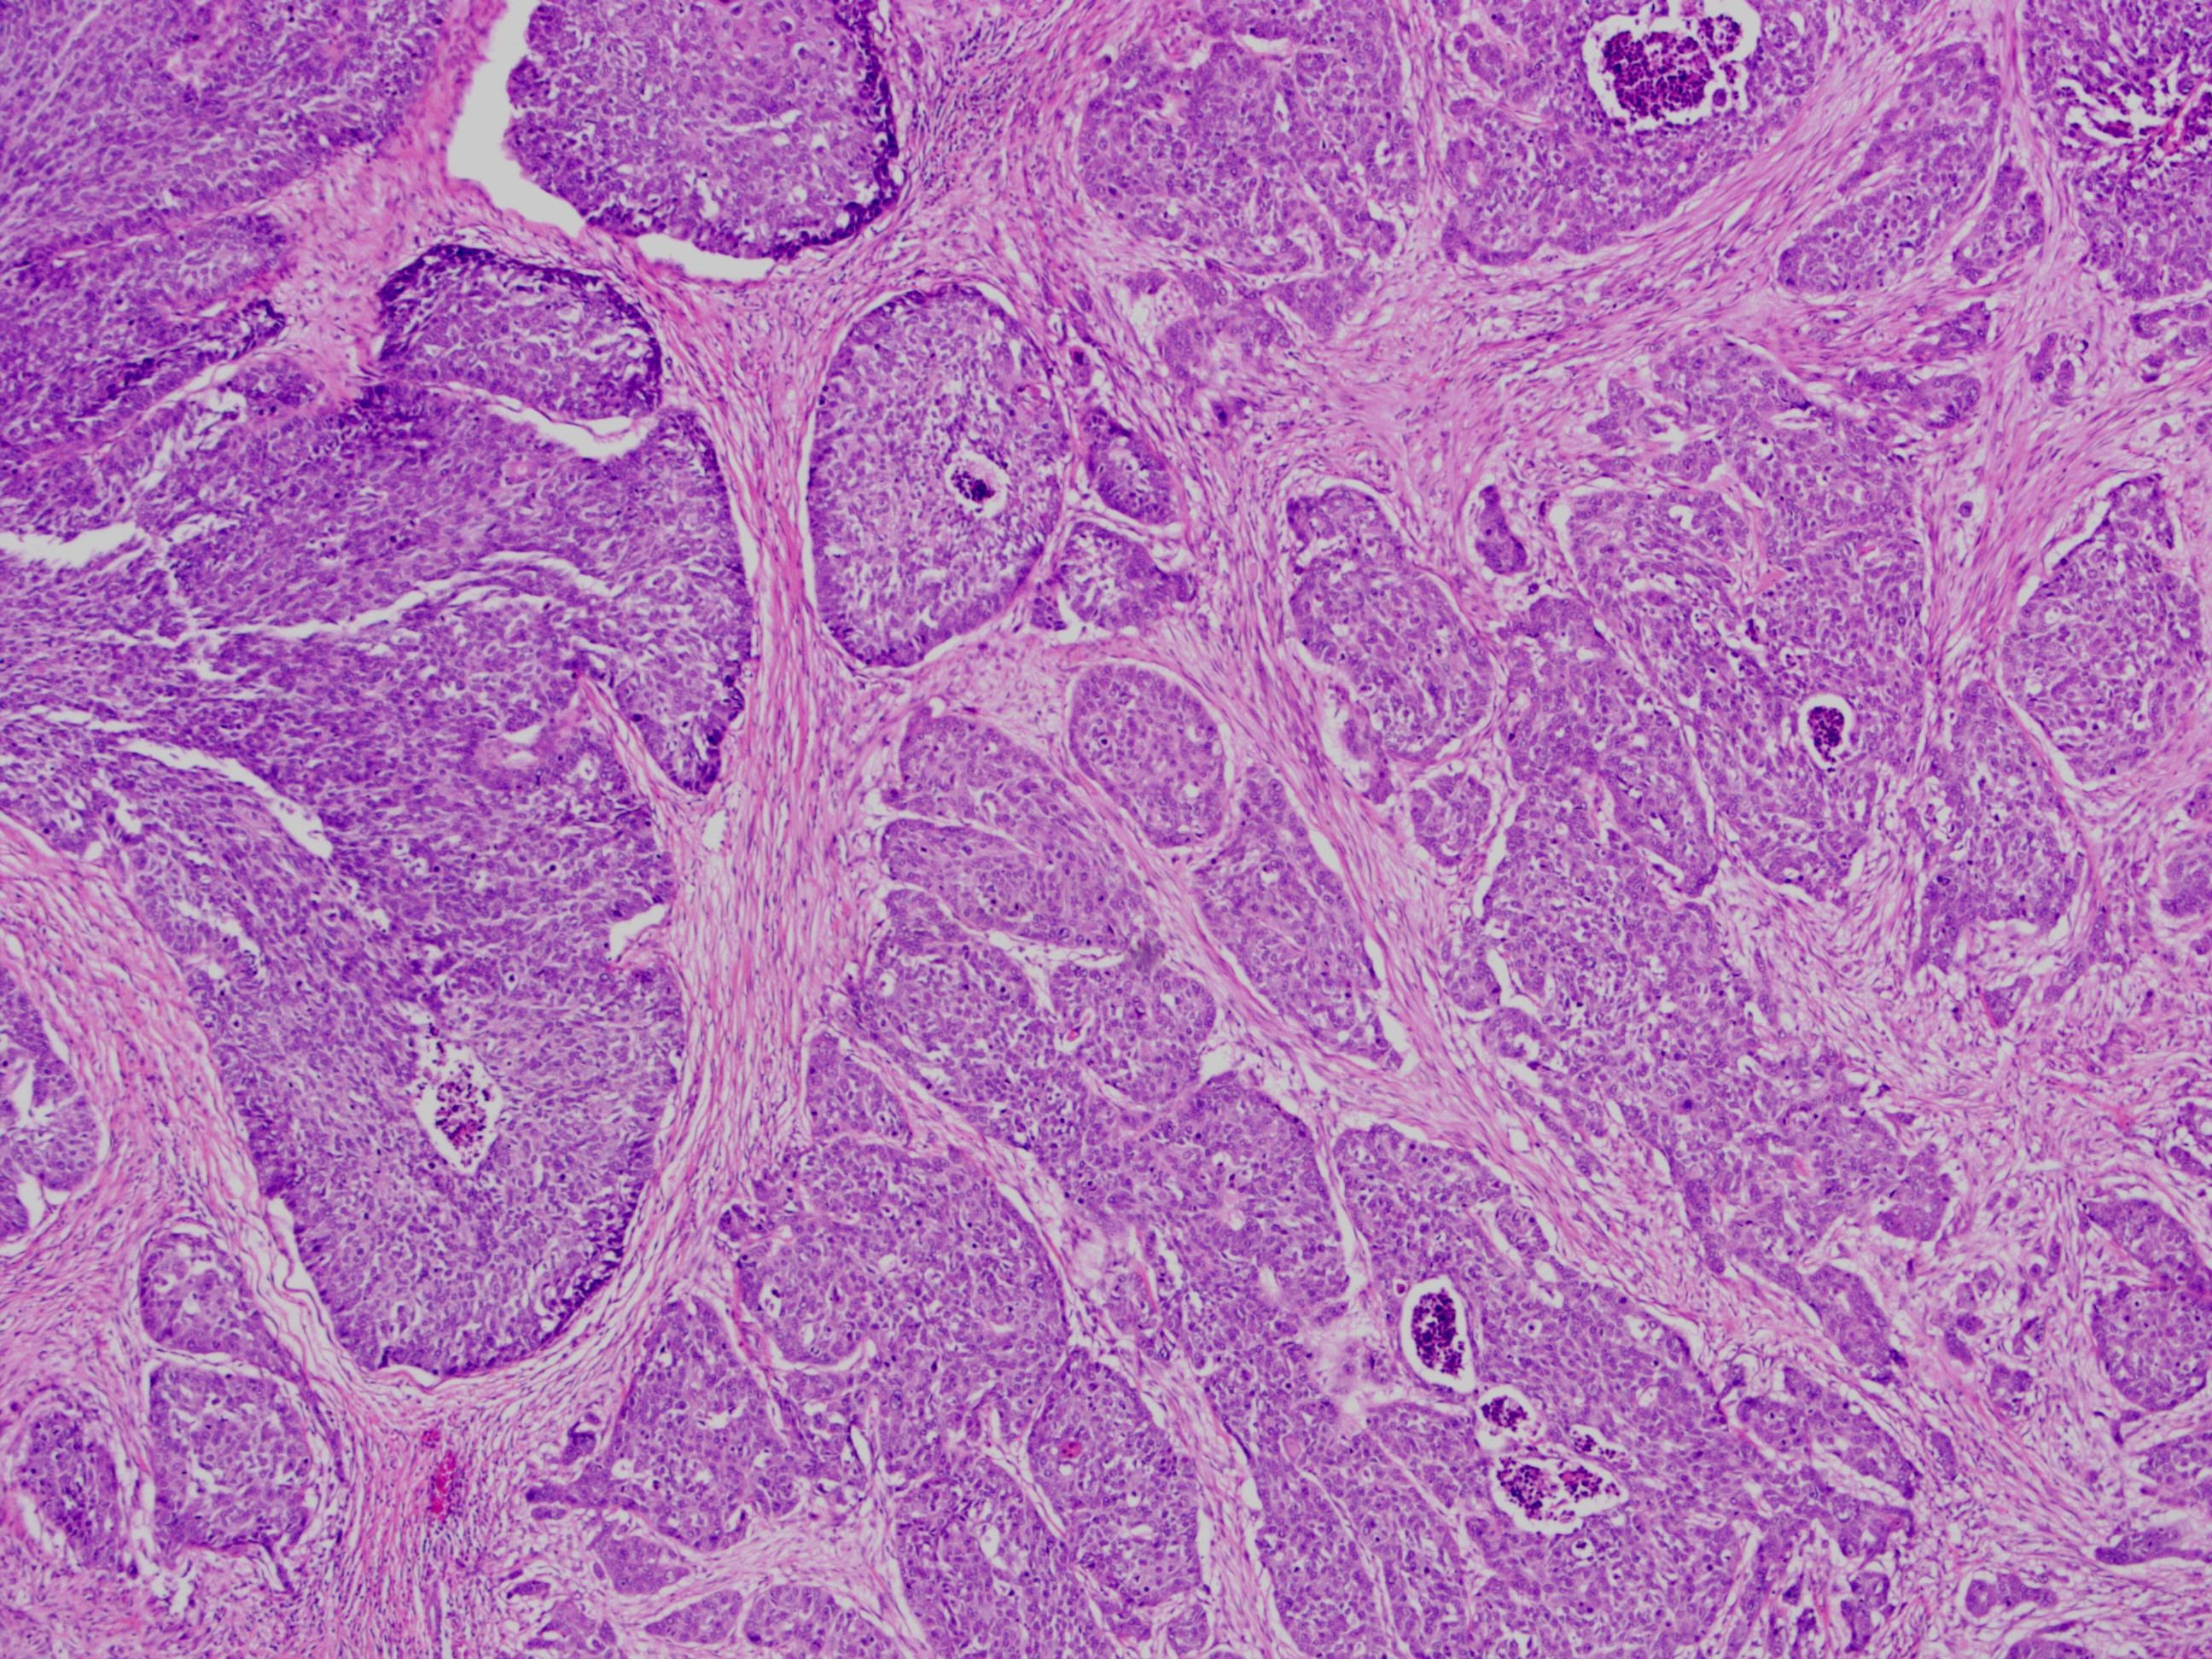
View 1: 4× objective.
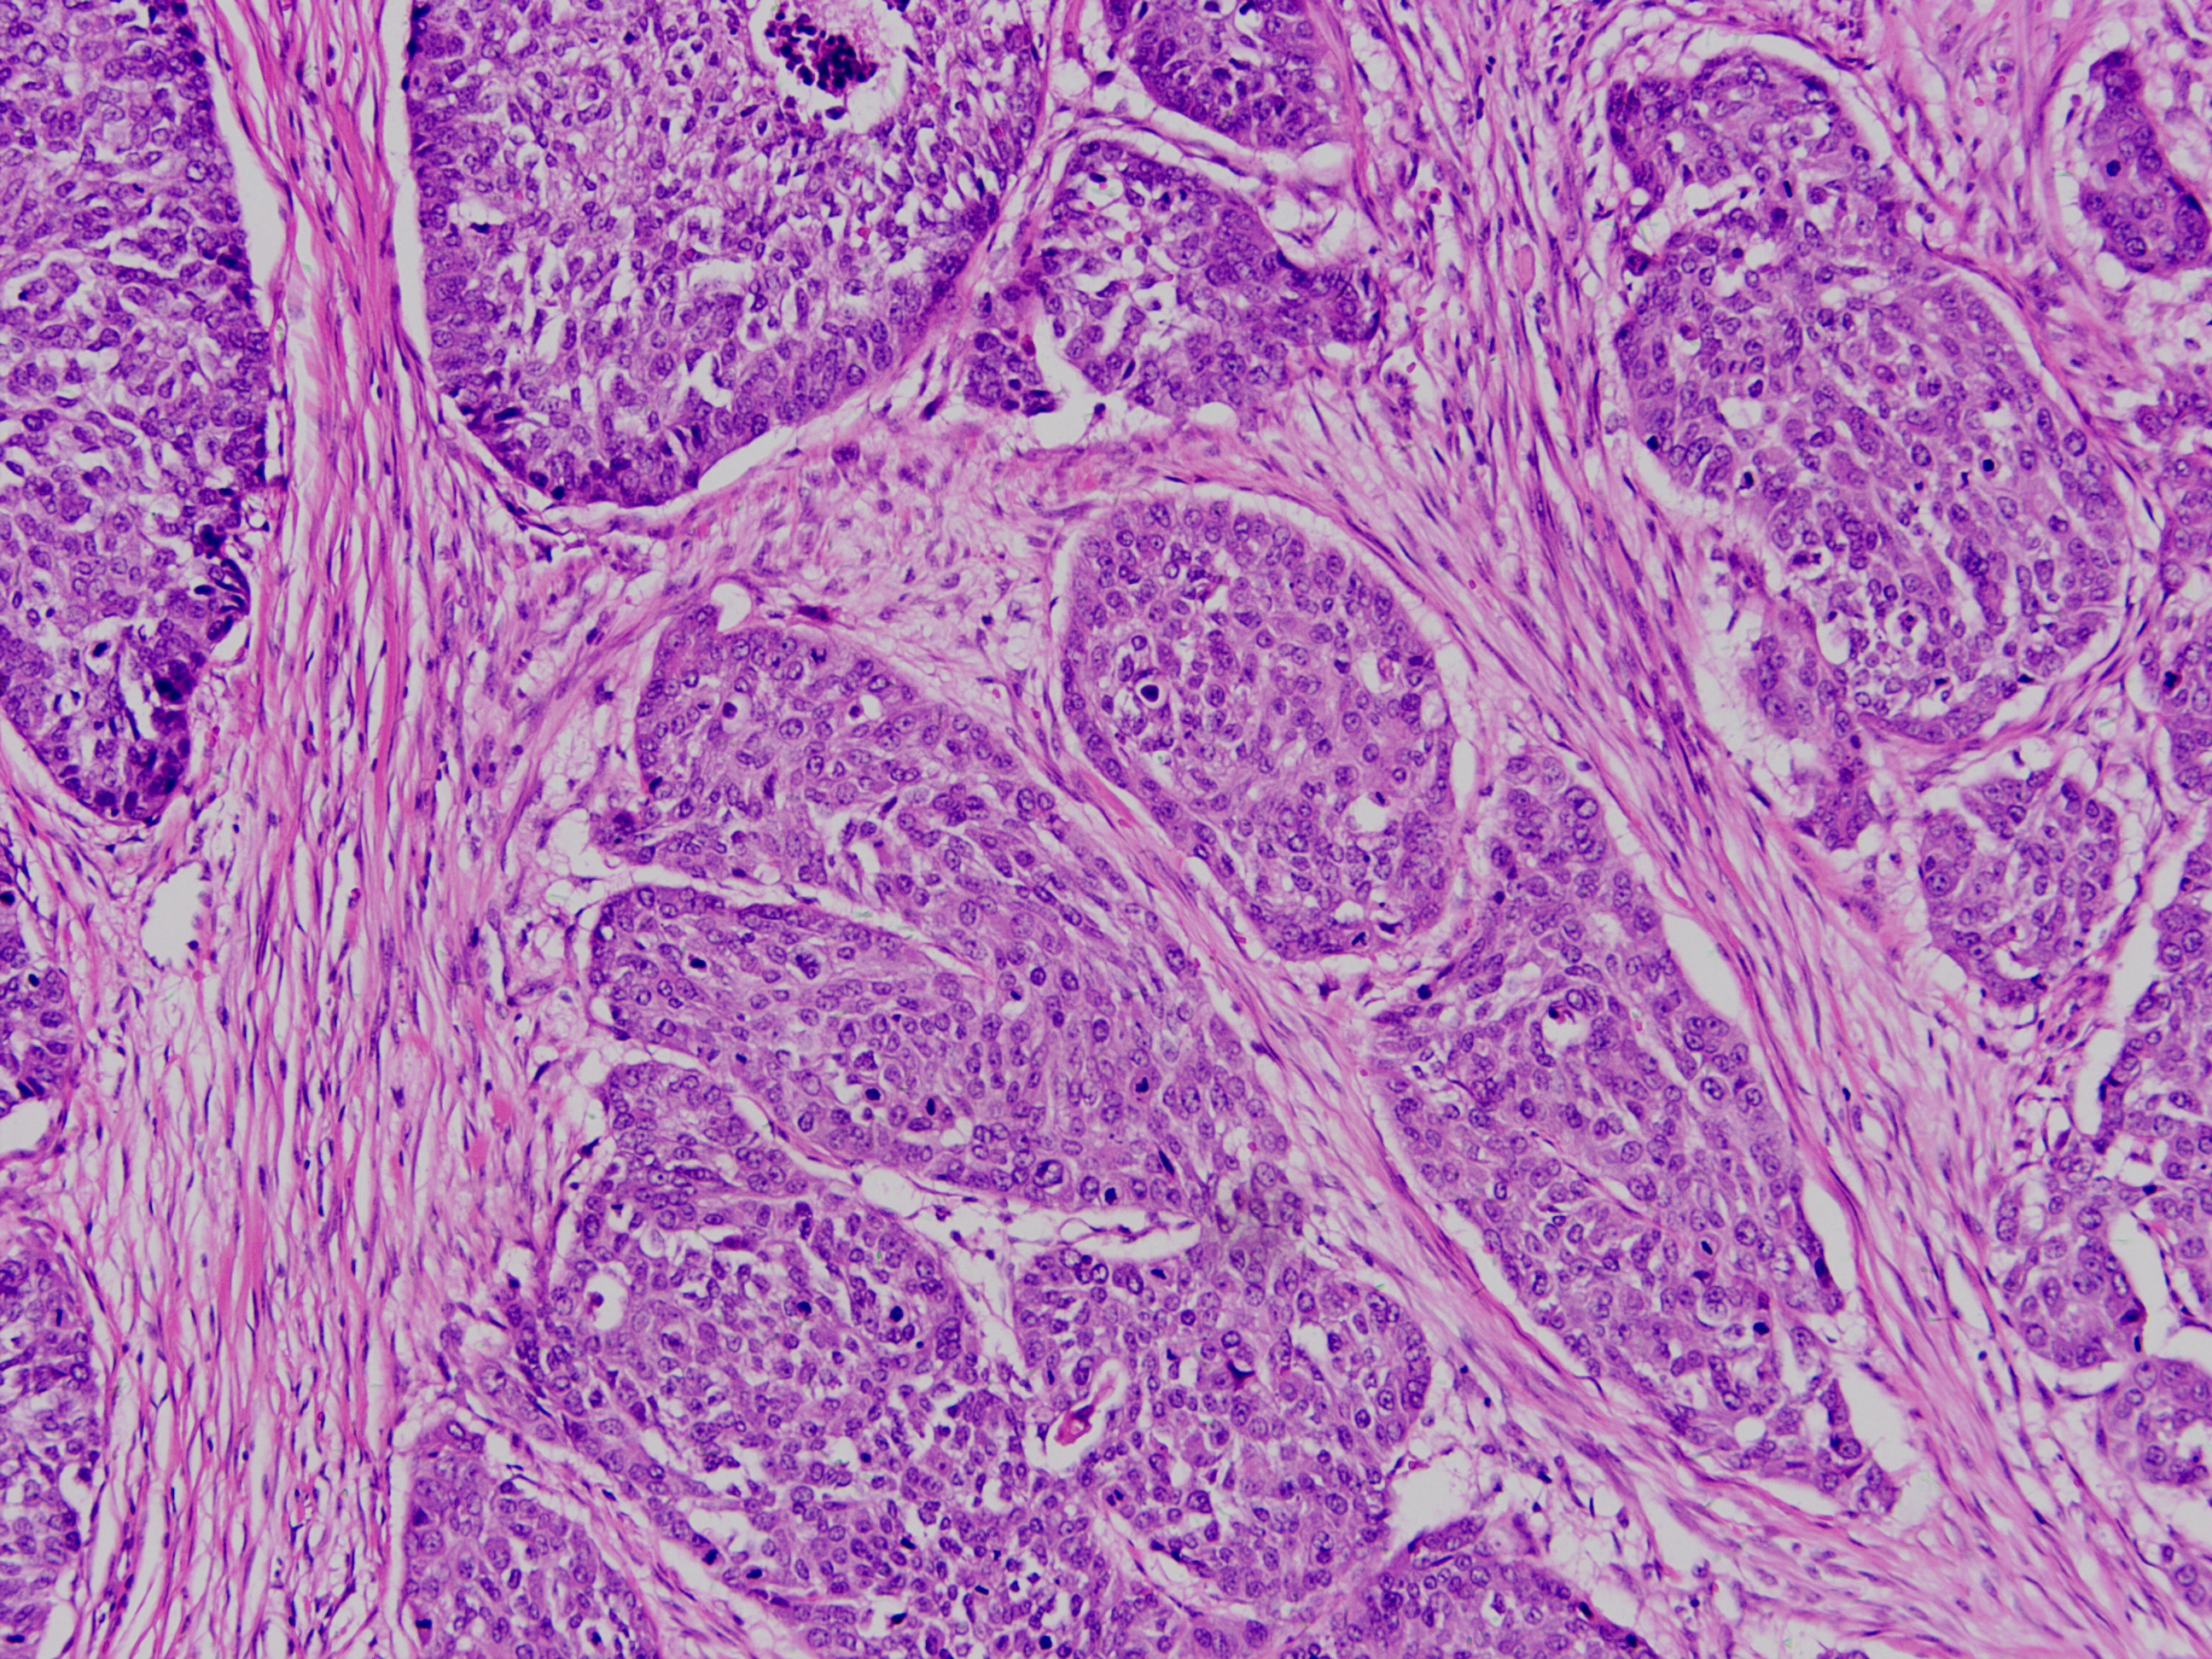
View 2: 10× objective.
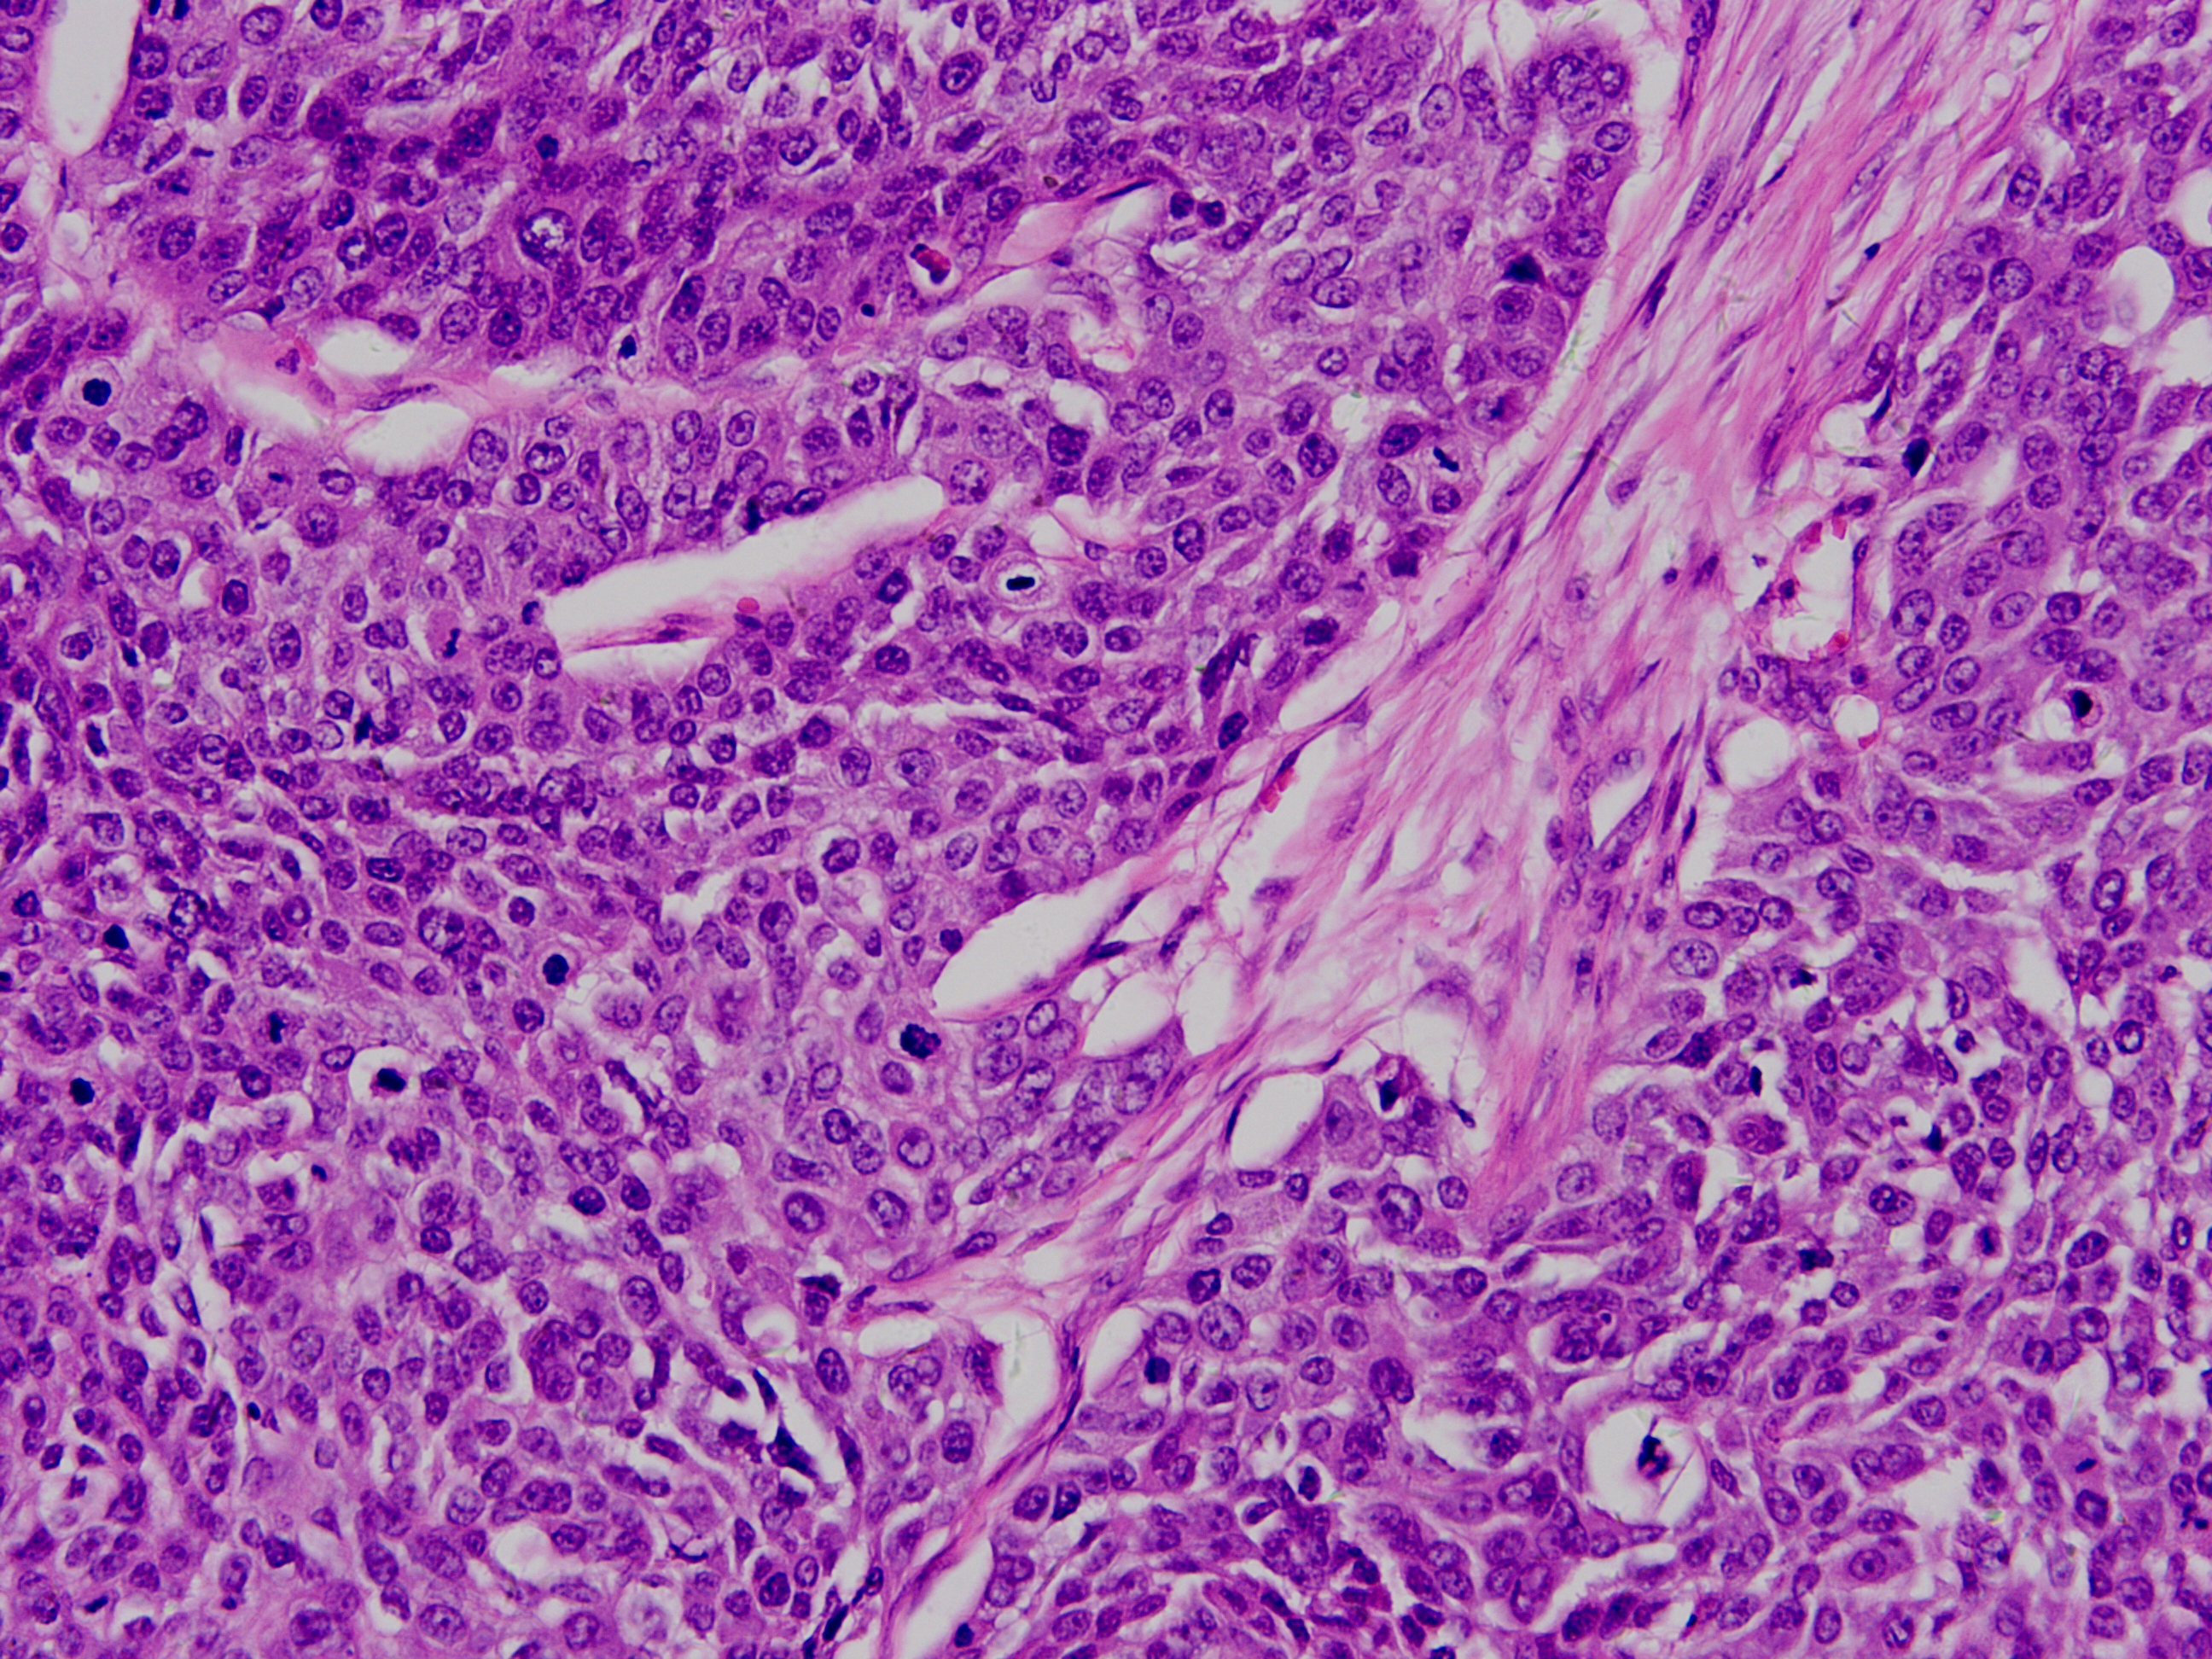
H&E section from the gingiva or jaw showing the tumor core.
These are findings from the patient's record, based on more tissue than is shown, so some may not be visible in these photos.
Diagnosis: squamous cell carcinoma
Tumor differentiation: poorly differentiated
Perineural invasion: none recorded
Vascular invasion: none recorded
Lymph node metastasis: none recorded
Resection margin: negative